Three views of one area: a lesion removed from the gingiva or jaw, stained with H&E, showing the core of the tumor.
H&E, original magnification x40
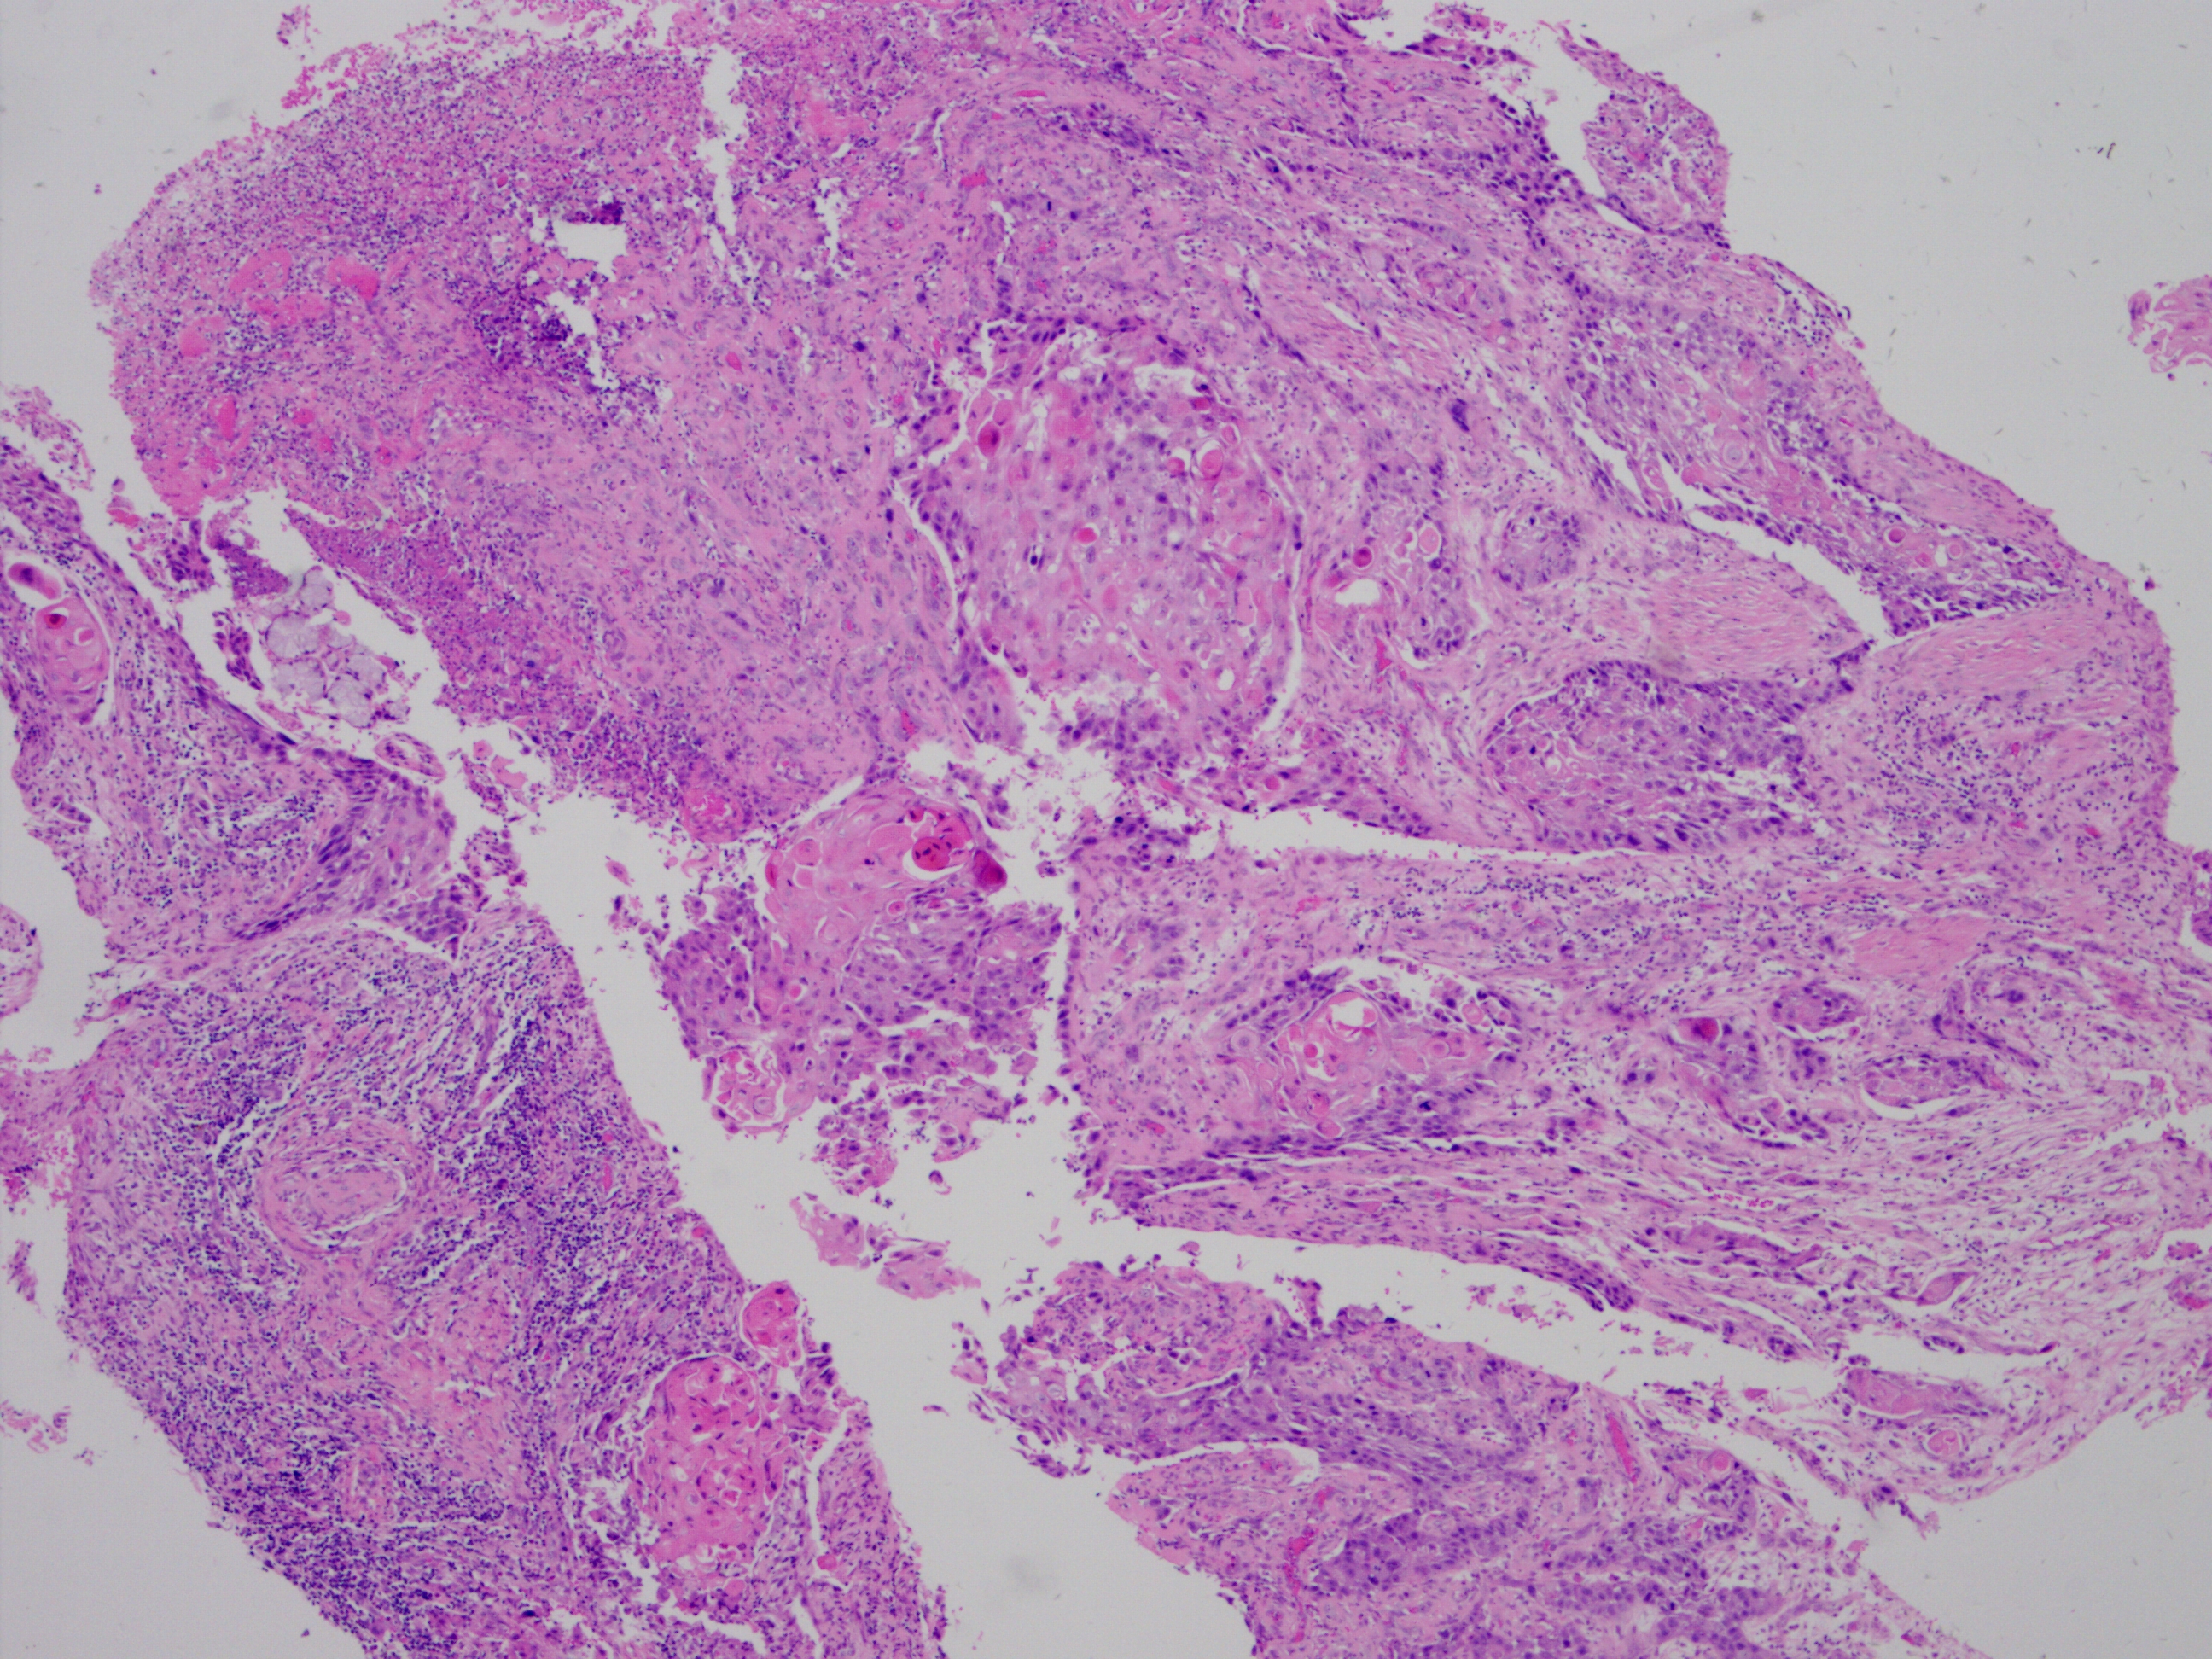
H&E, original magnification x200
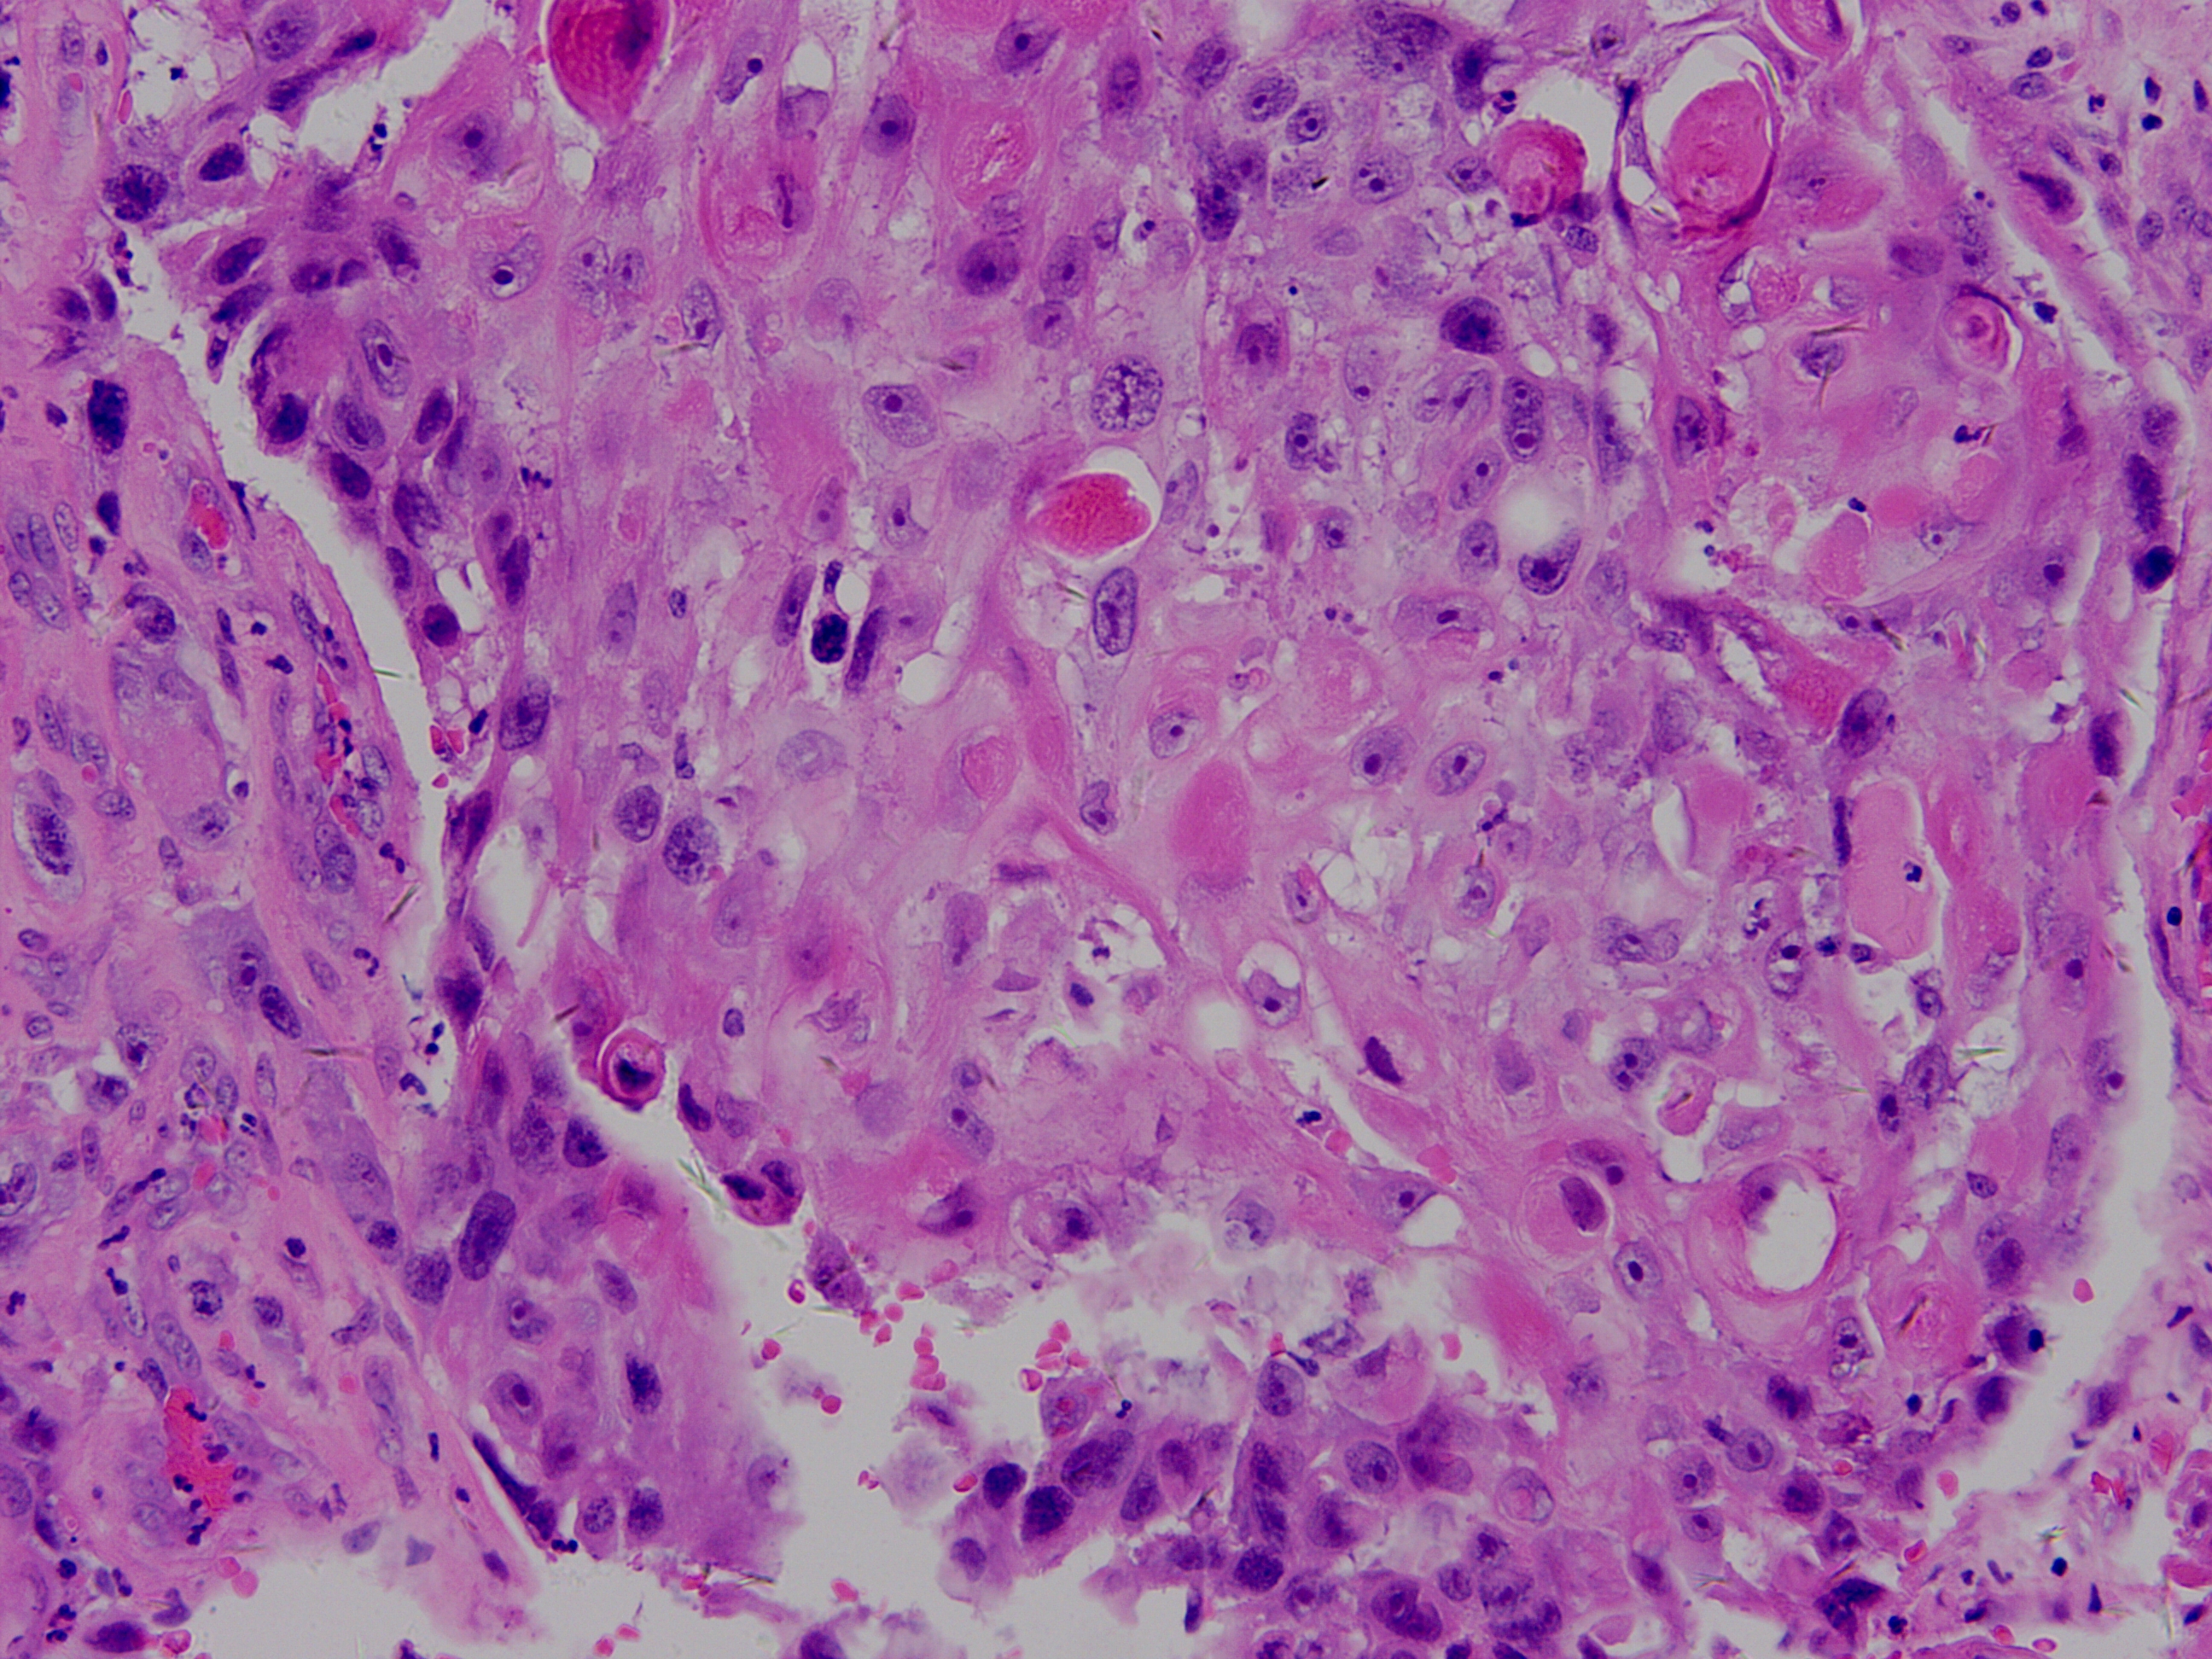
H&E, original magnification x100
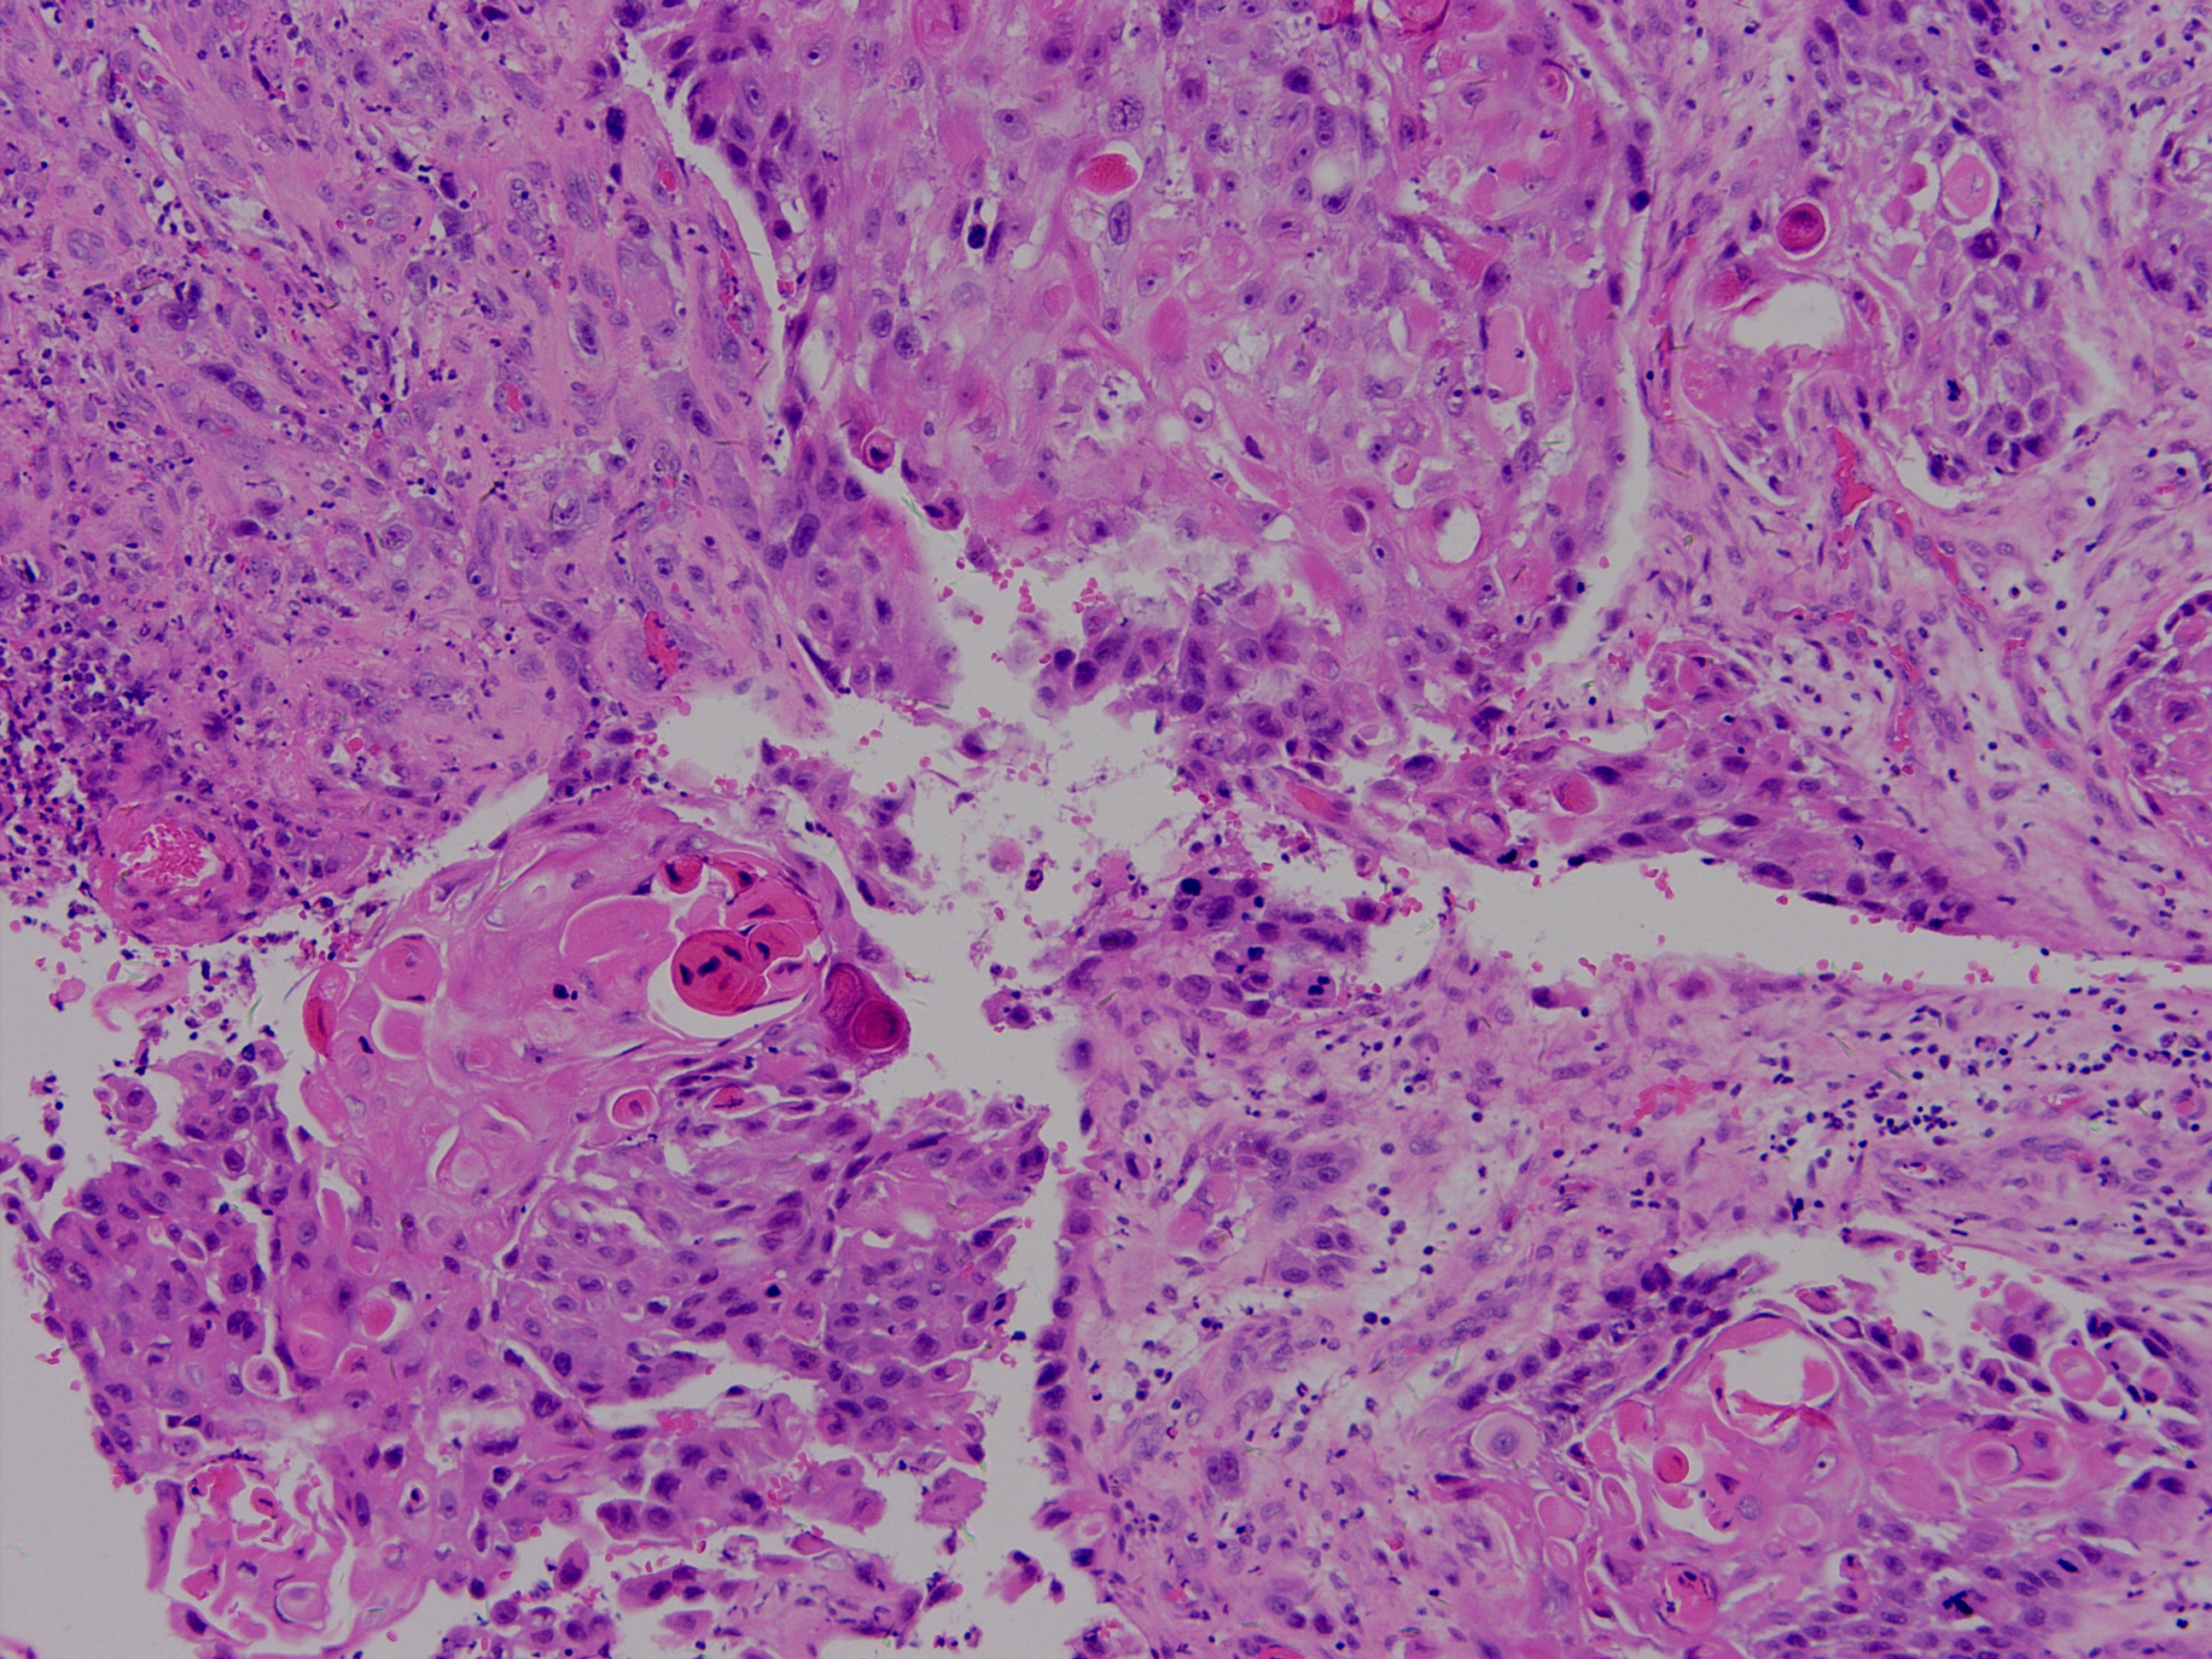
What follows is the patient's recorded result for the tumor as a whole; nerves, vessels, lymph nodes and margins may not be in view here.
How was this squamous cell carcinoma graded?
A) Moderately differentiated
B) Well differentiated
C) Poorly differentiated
Moderately differentiated (option A).
The record shows no vascular invasion, perineural invasion or regional lymph node metastasis. The resection margin was negative.